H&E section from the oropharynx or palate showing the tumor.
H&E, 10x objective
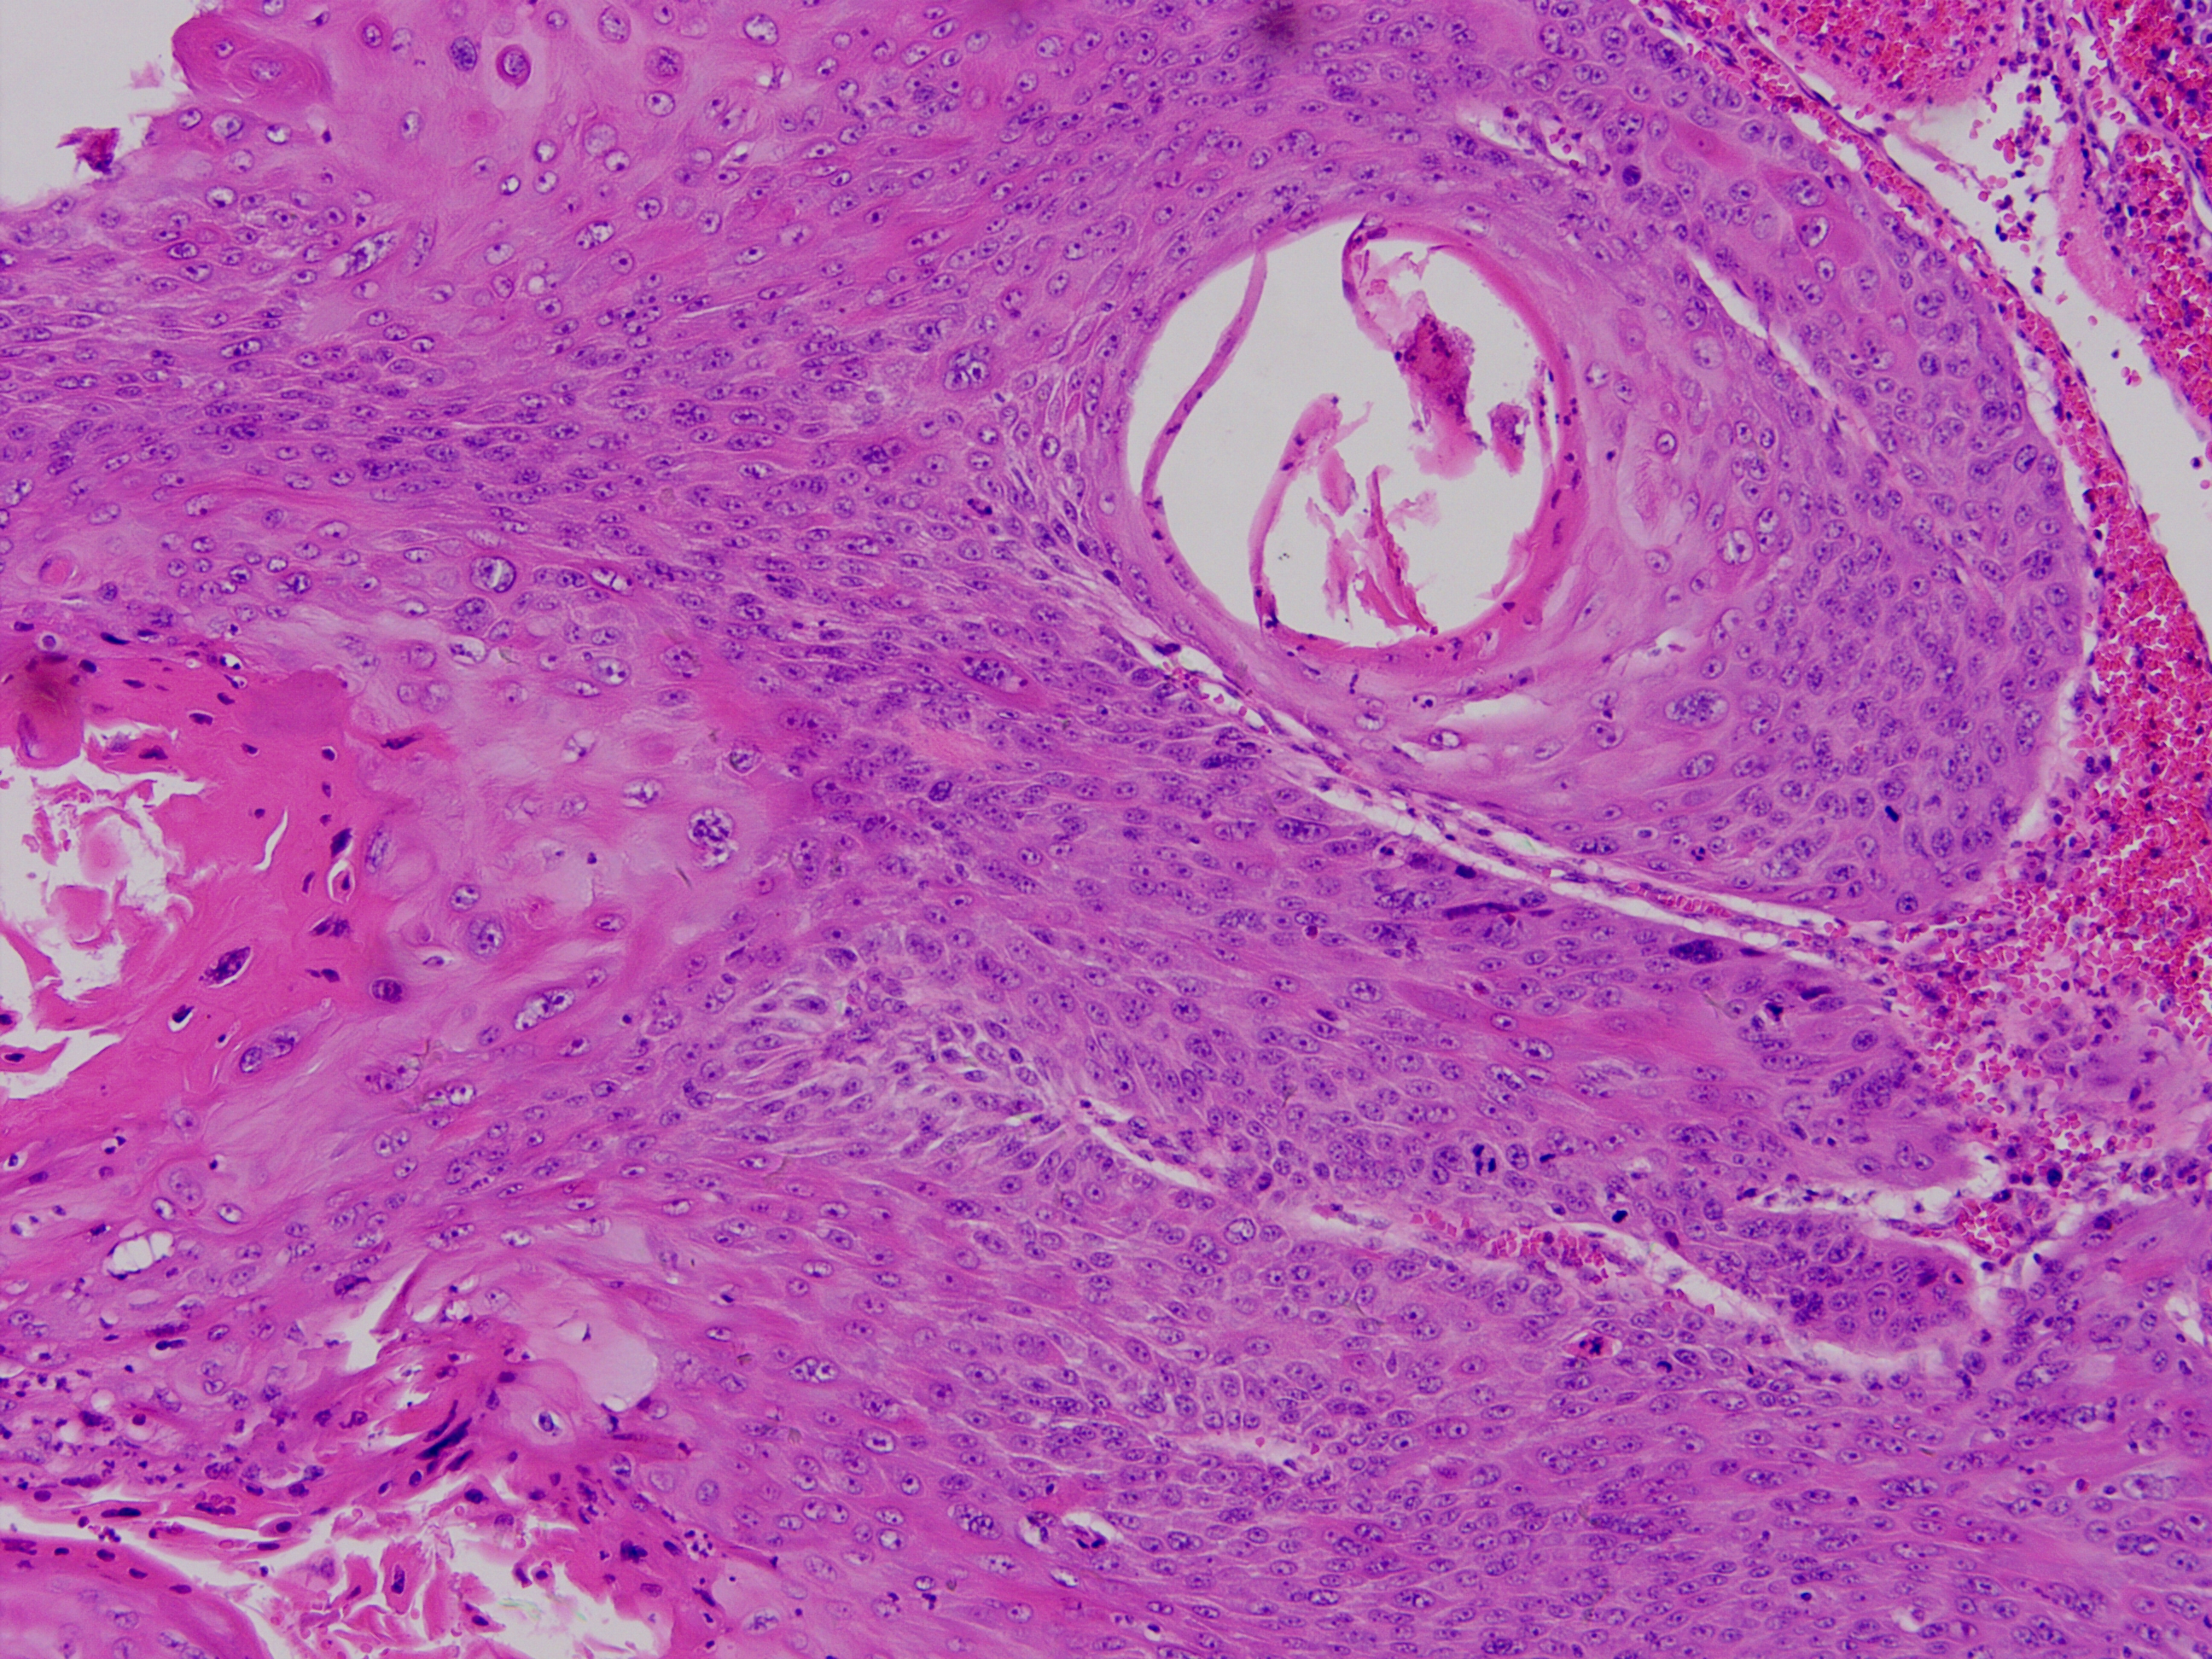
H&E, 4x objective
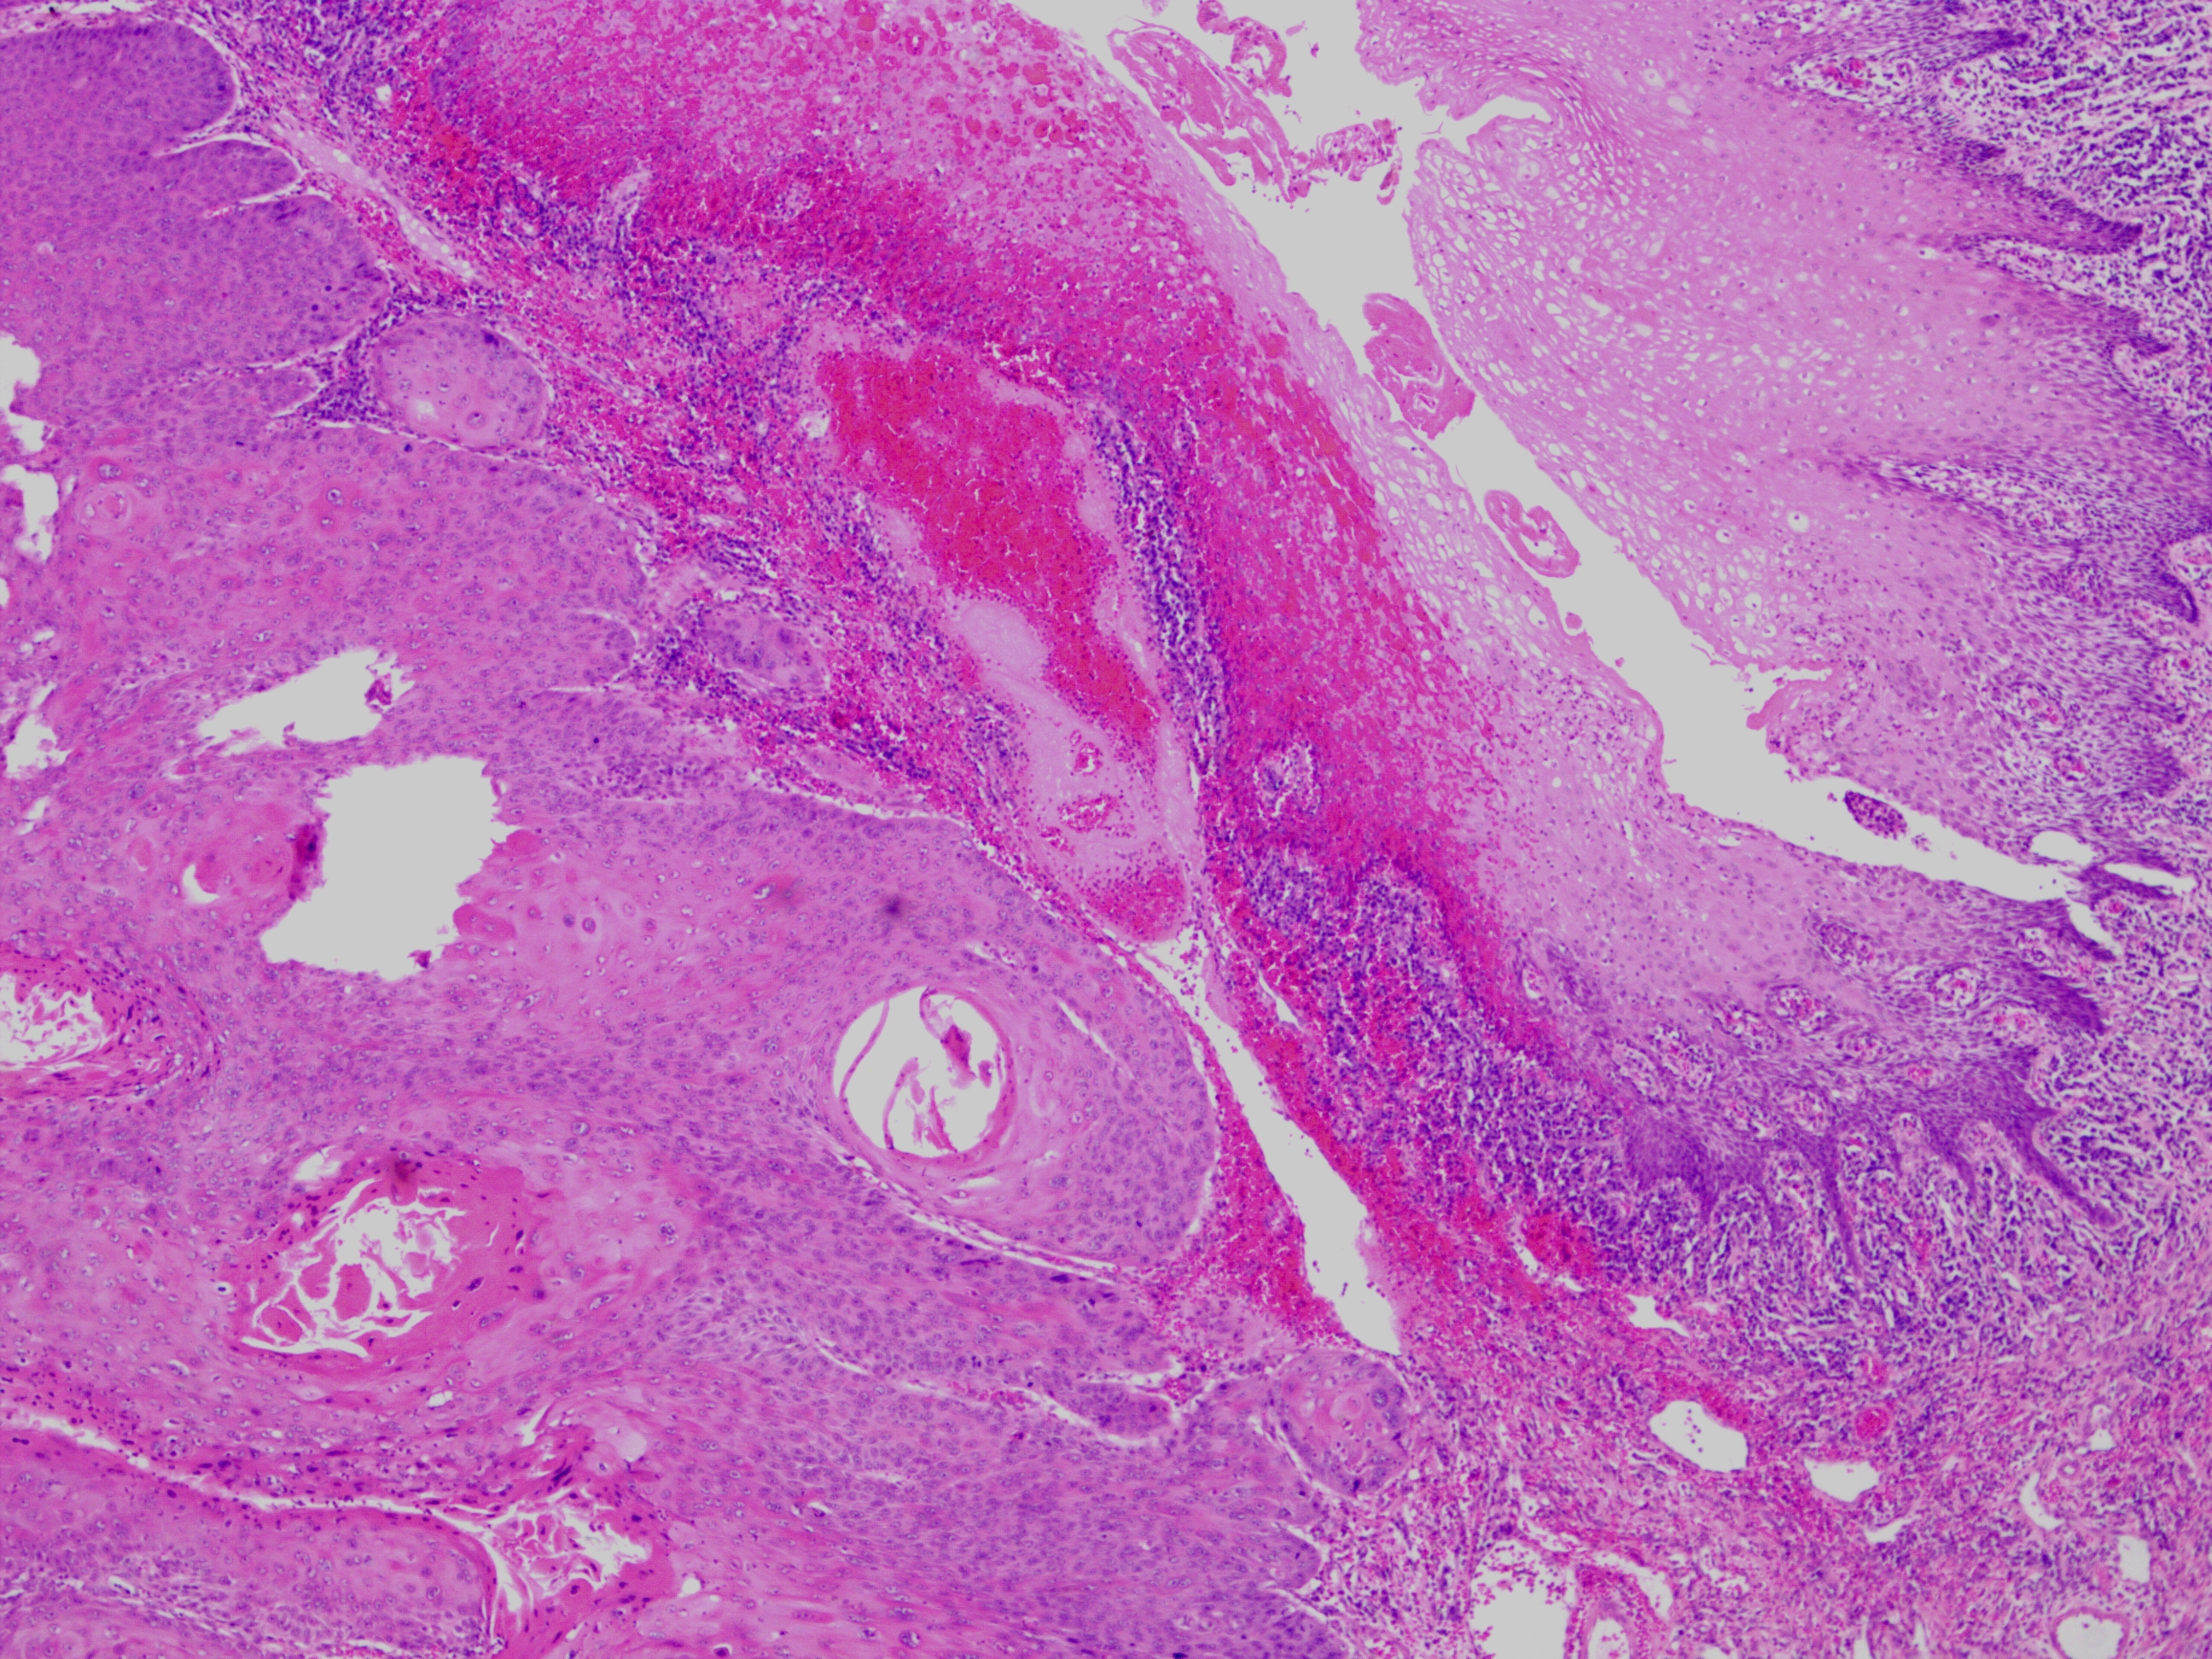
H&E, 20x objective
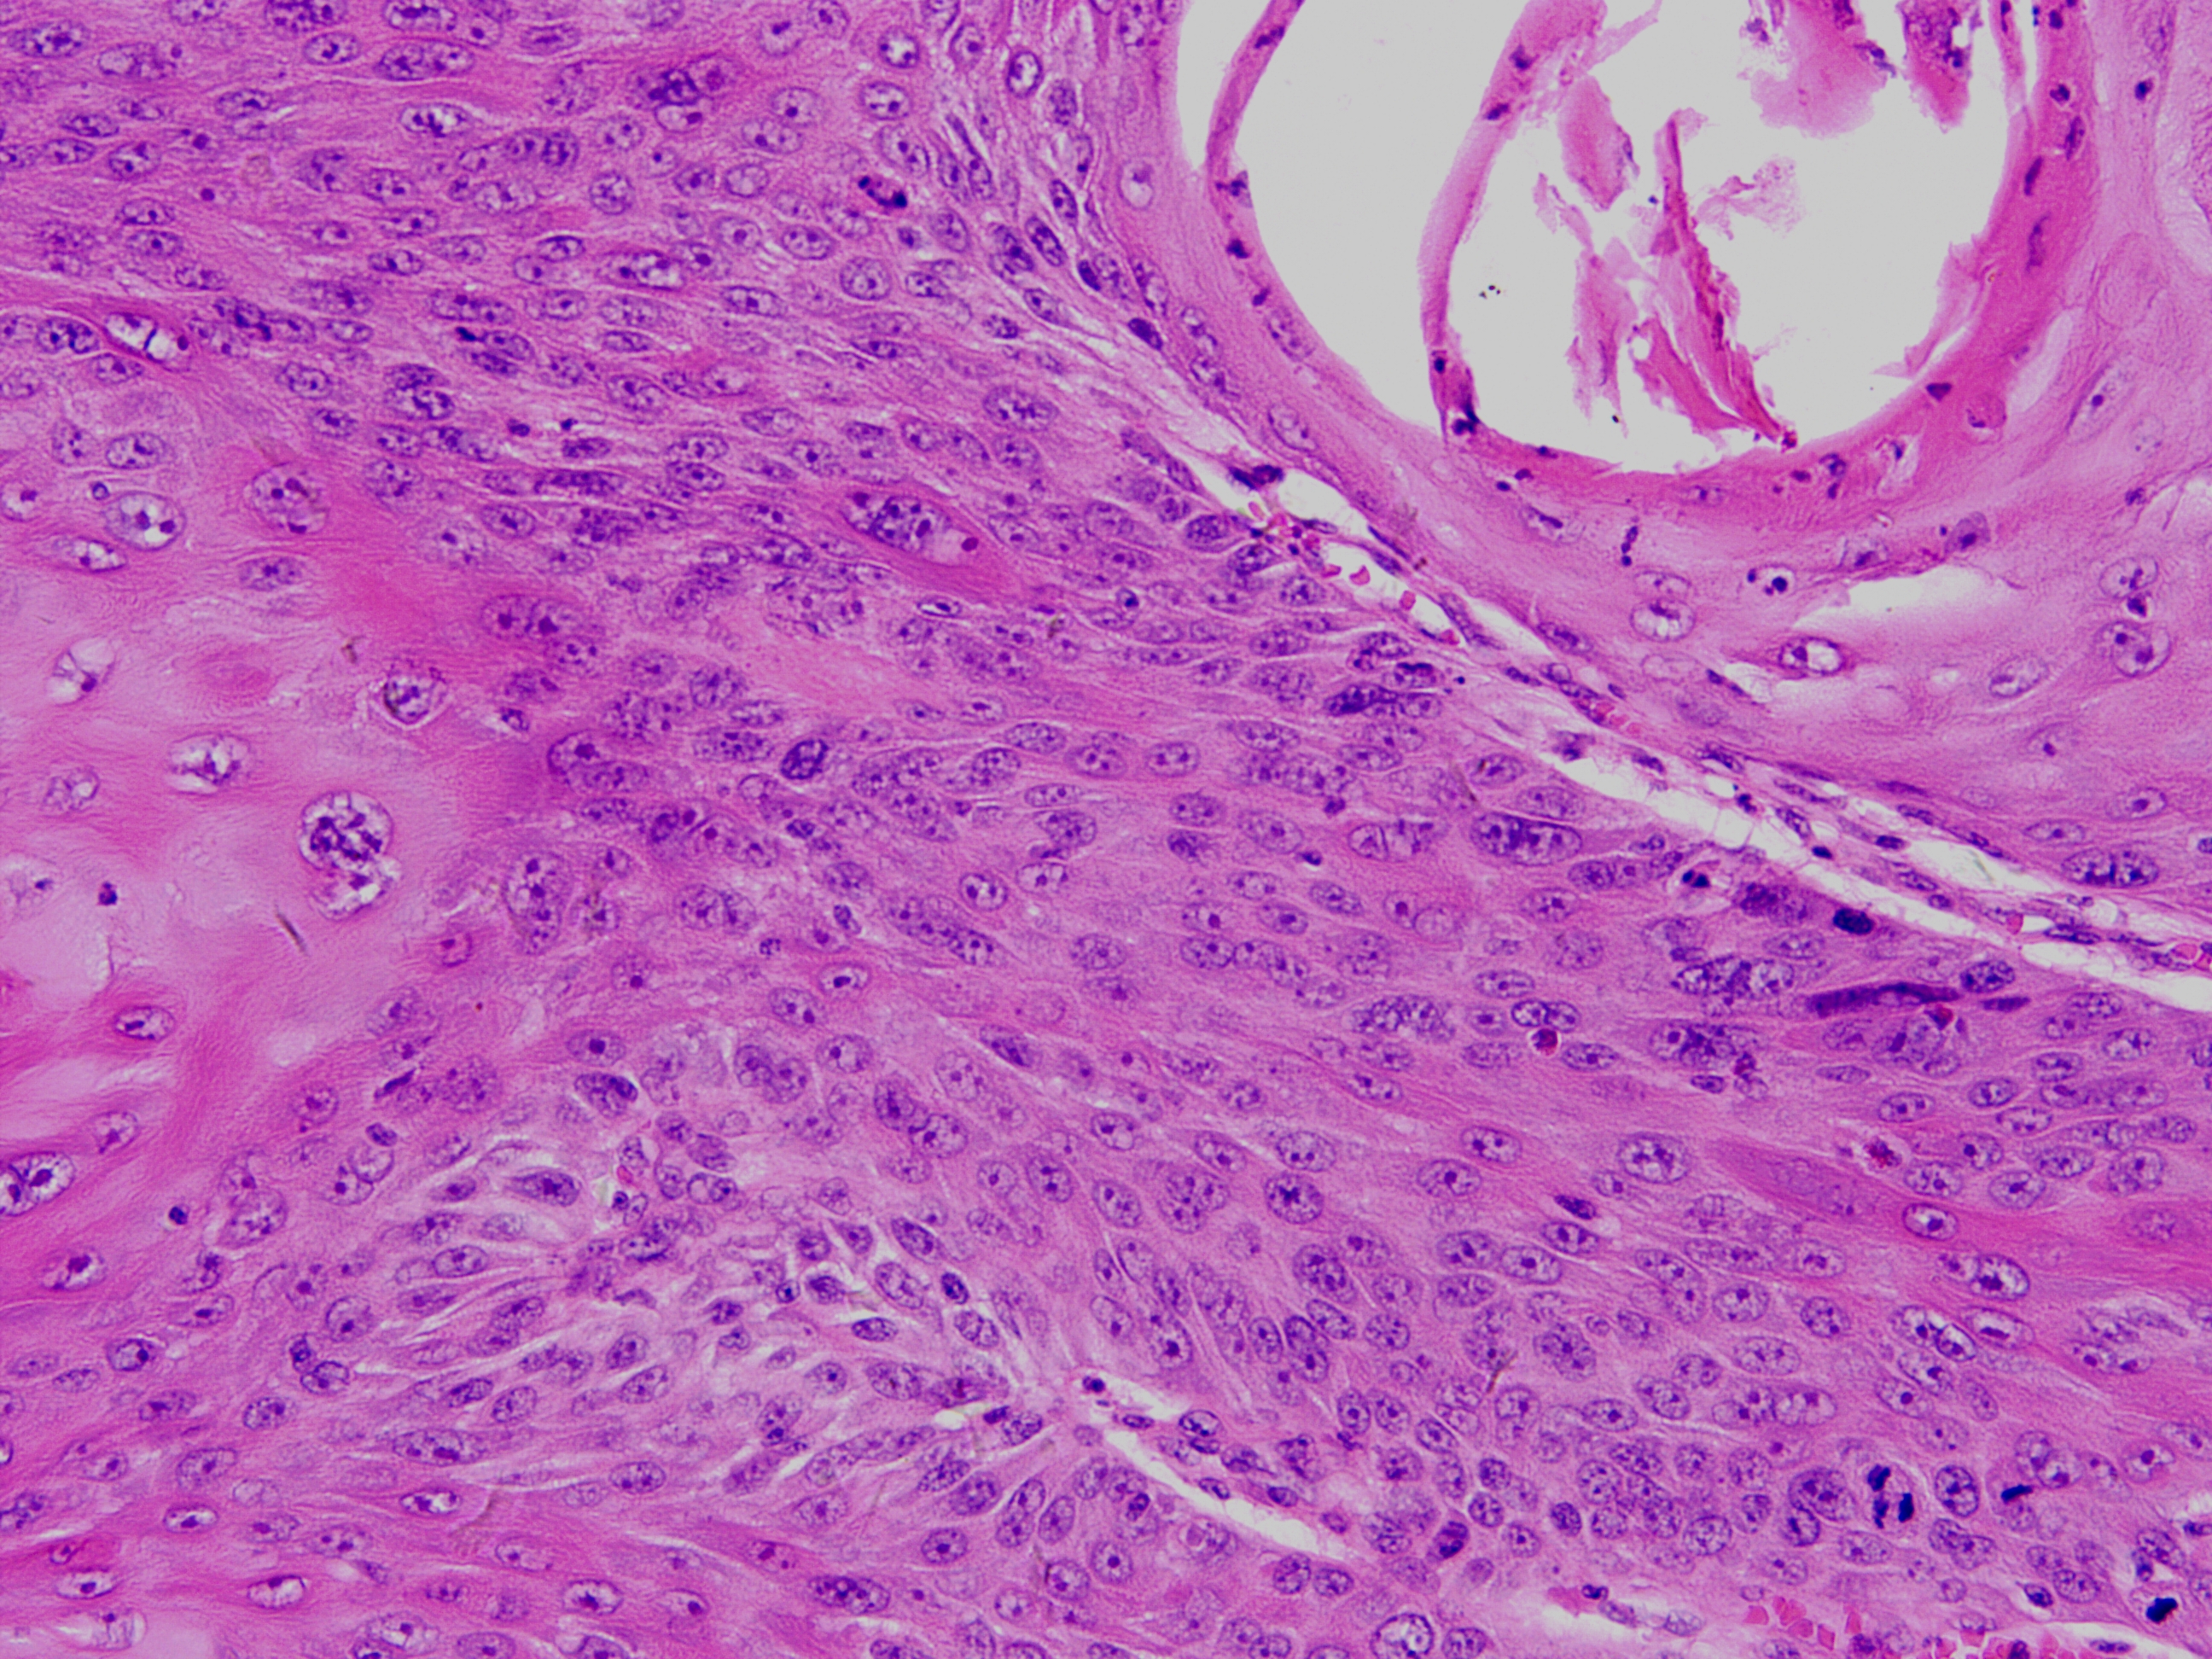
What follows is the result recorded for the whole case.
Diagnosis: squamous cell carcinoma
Tumor differentiation: well differentiated